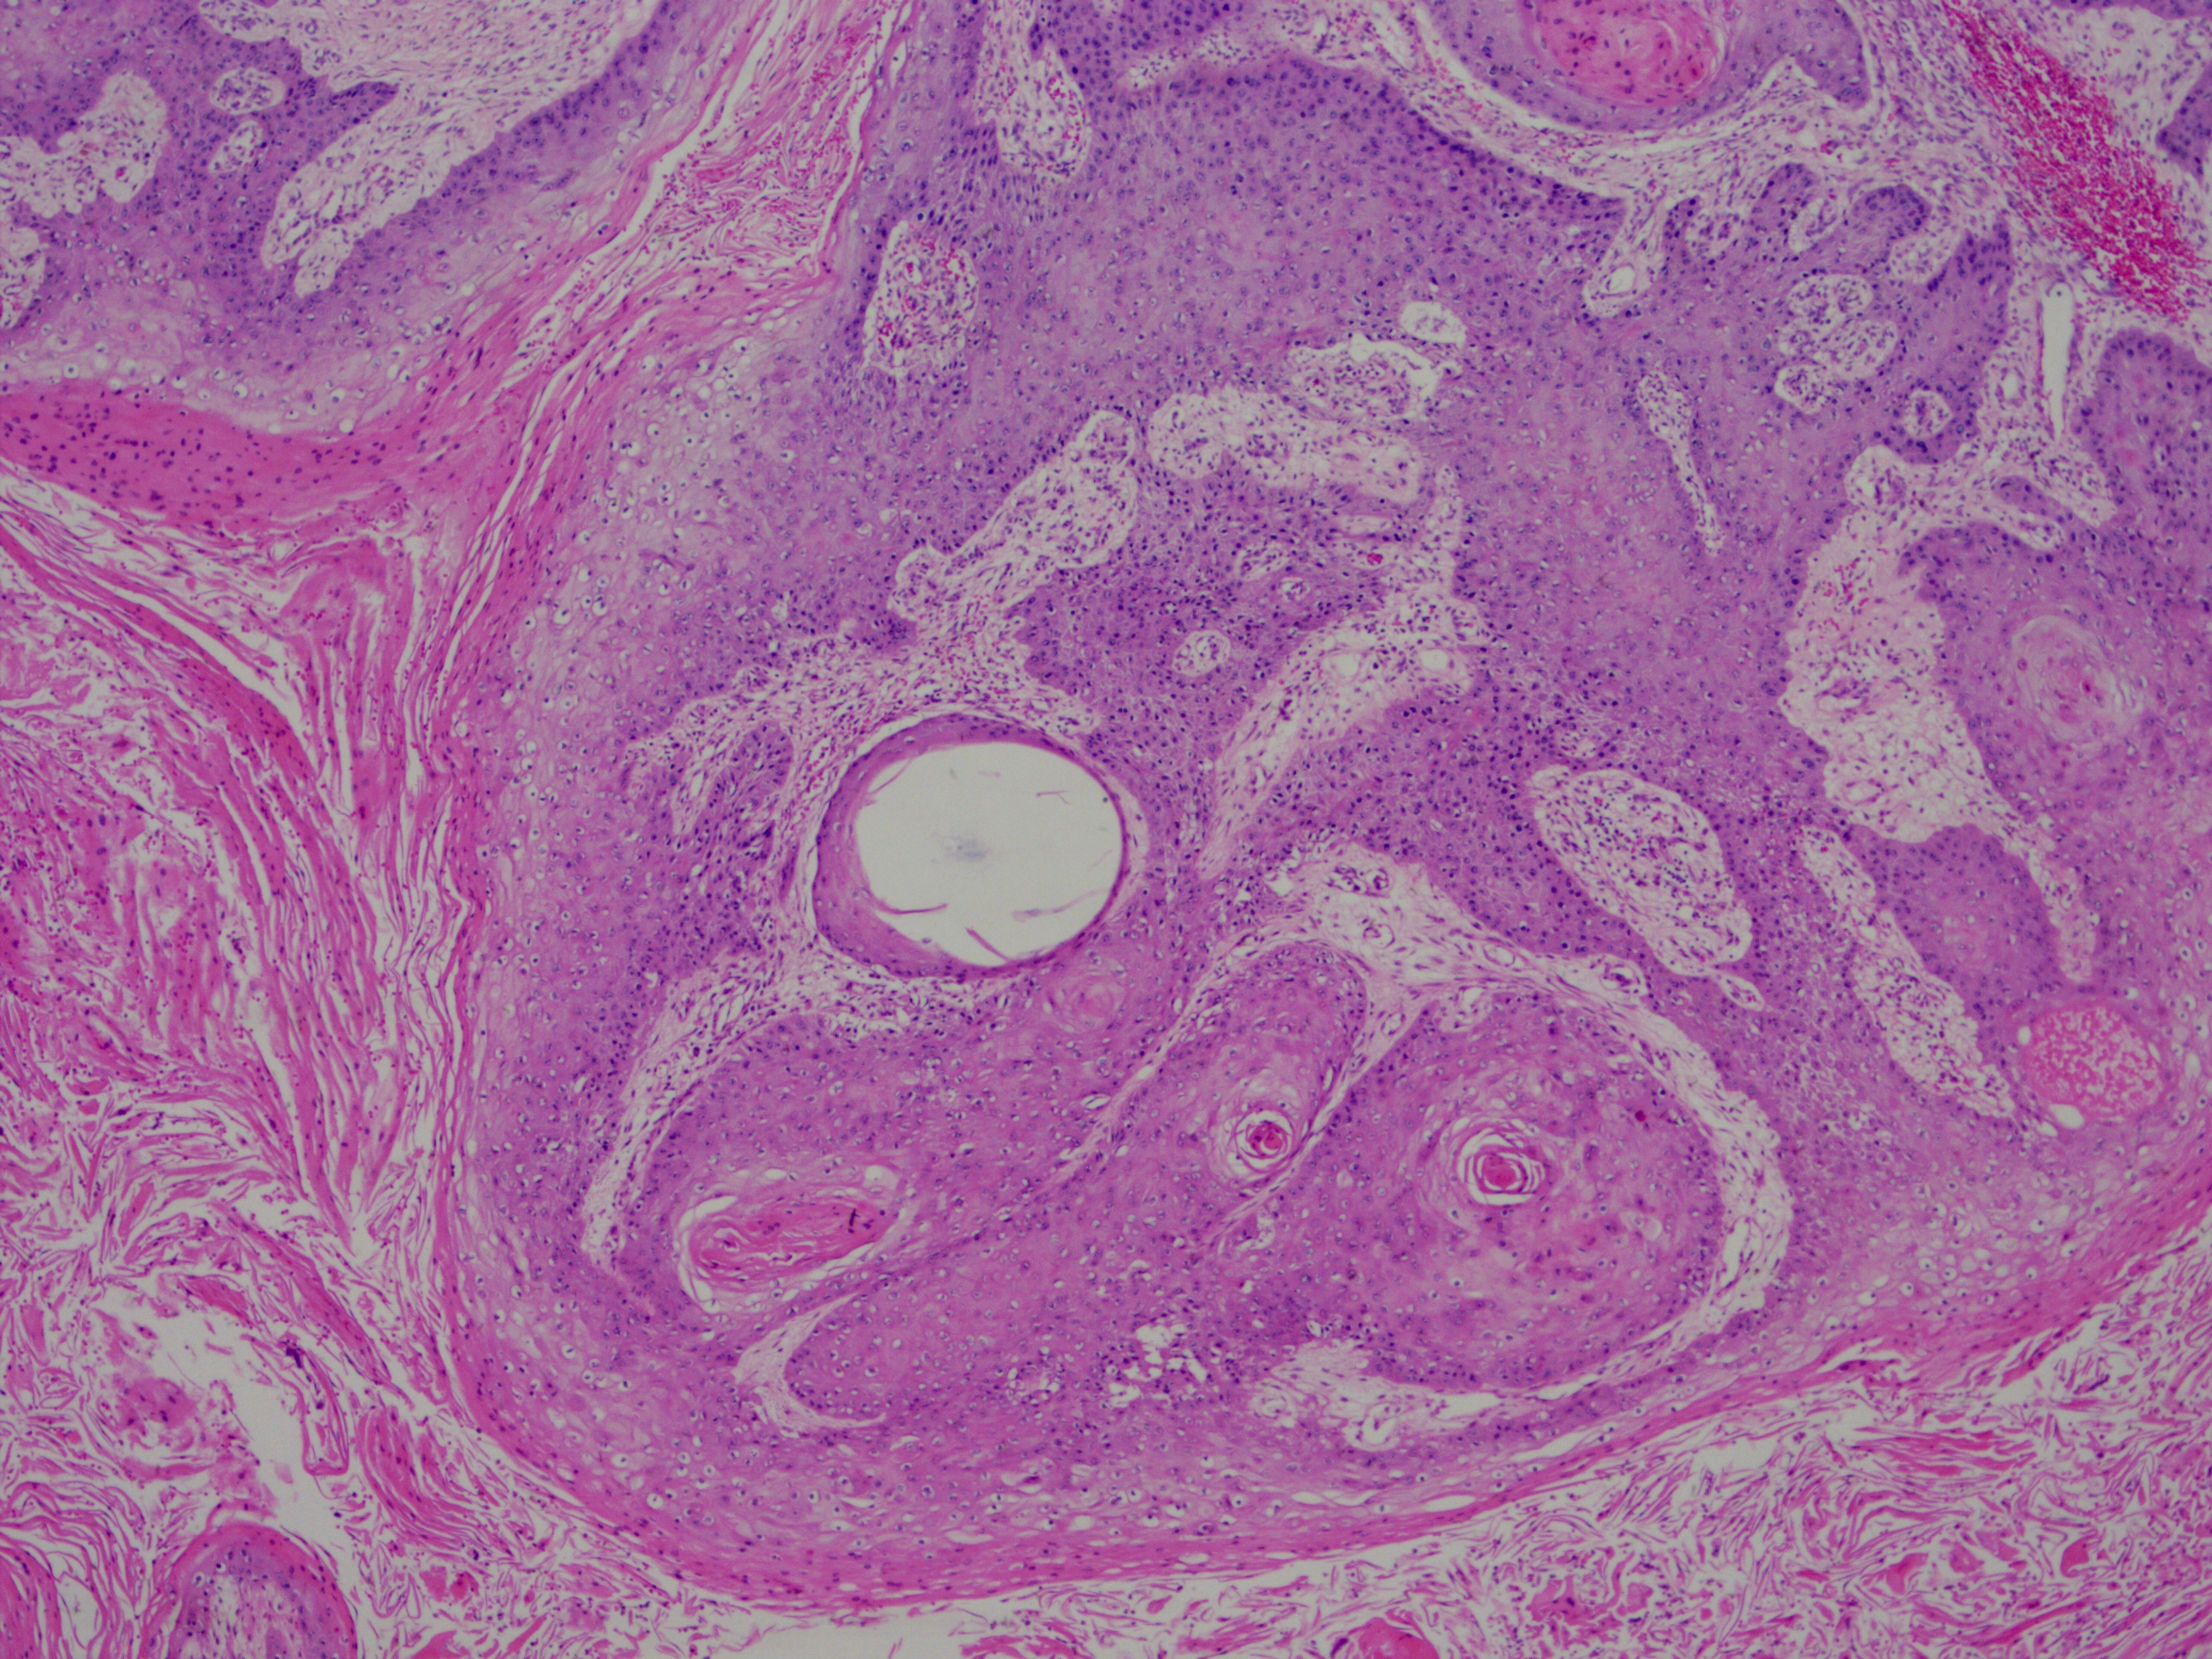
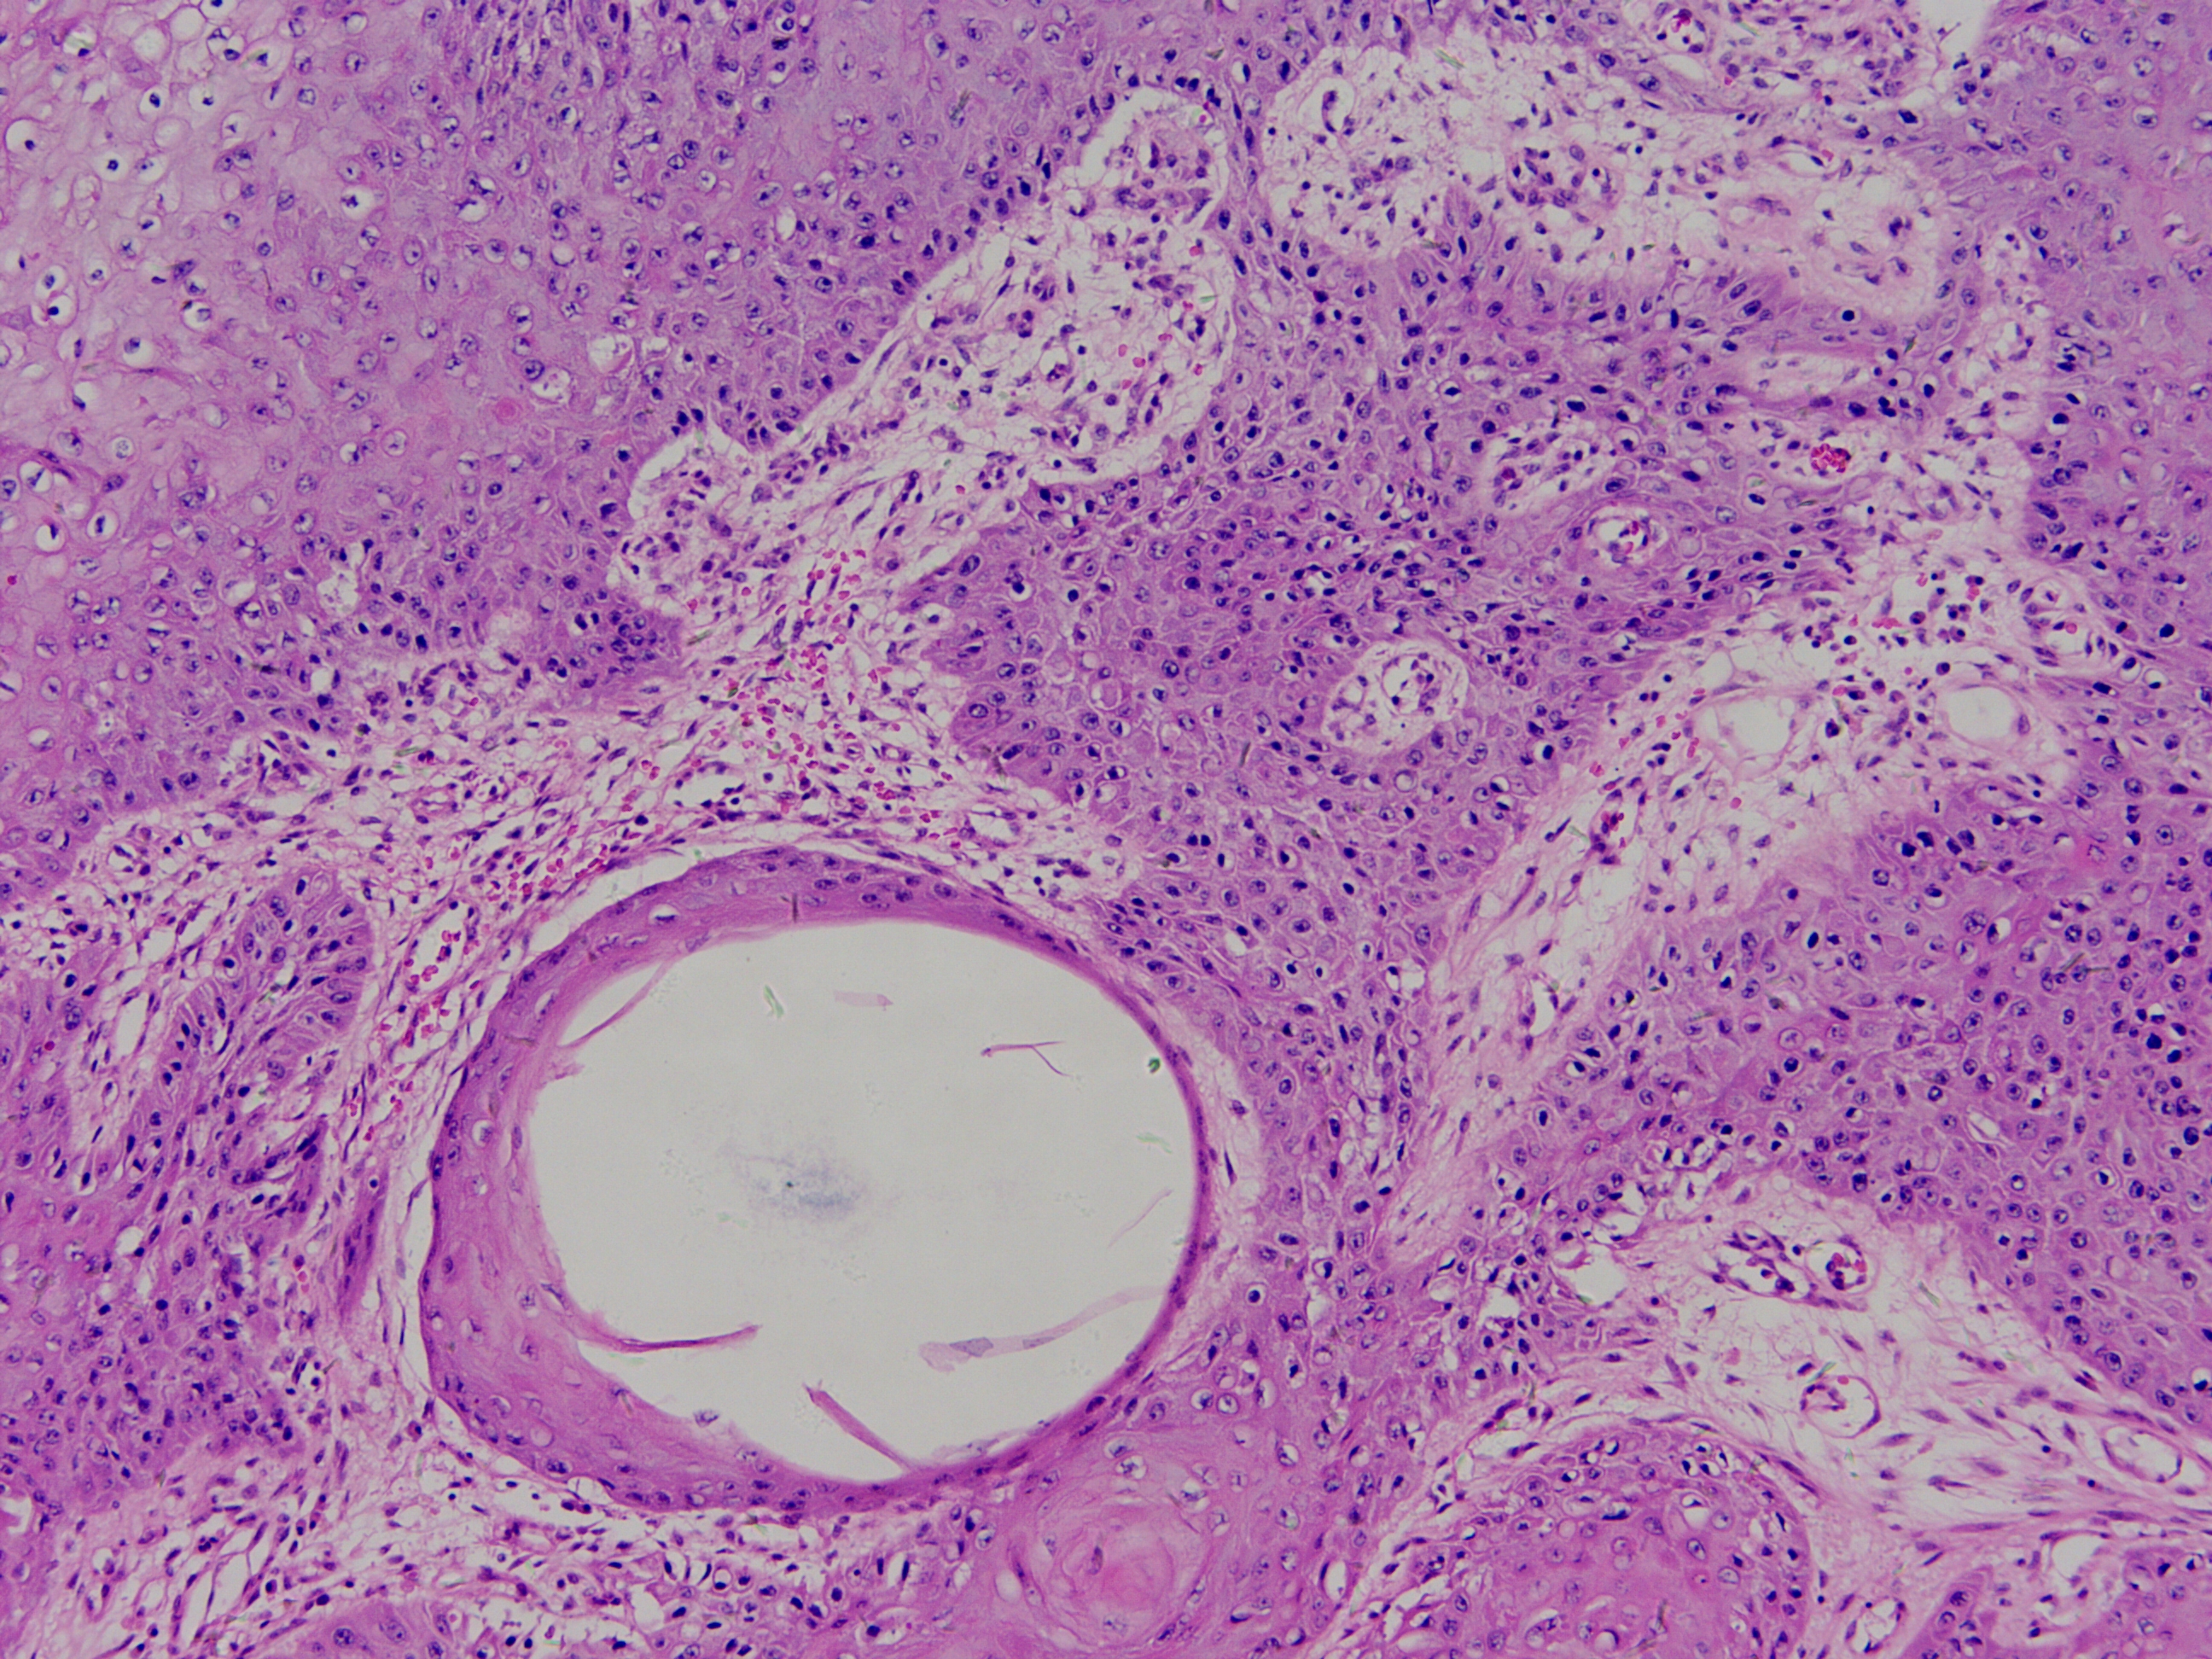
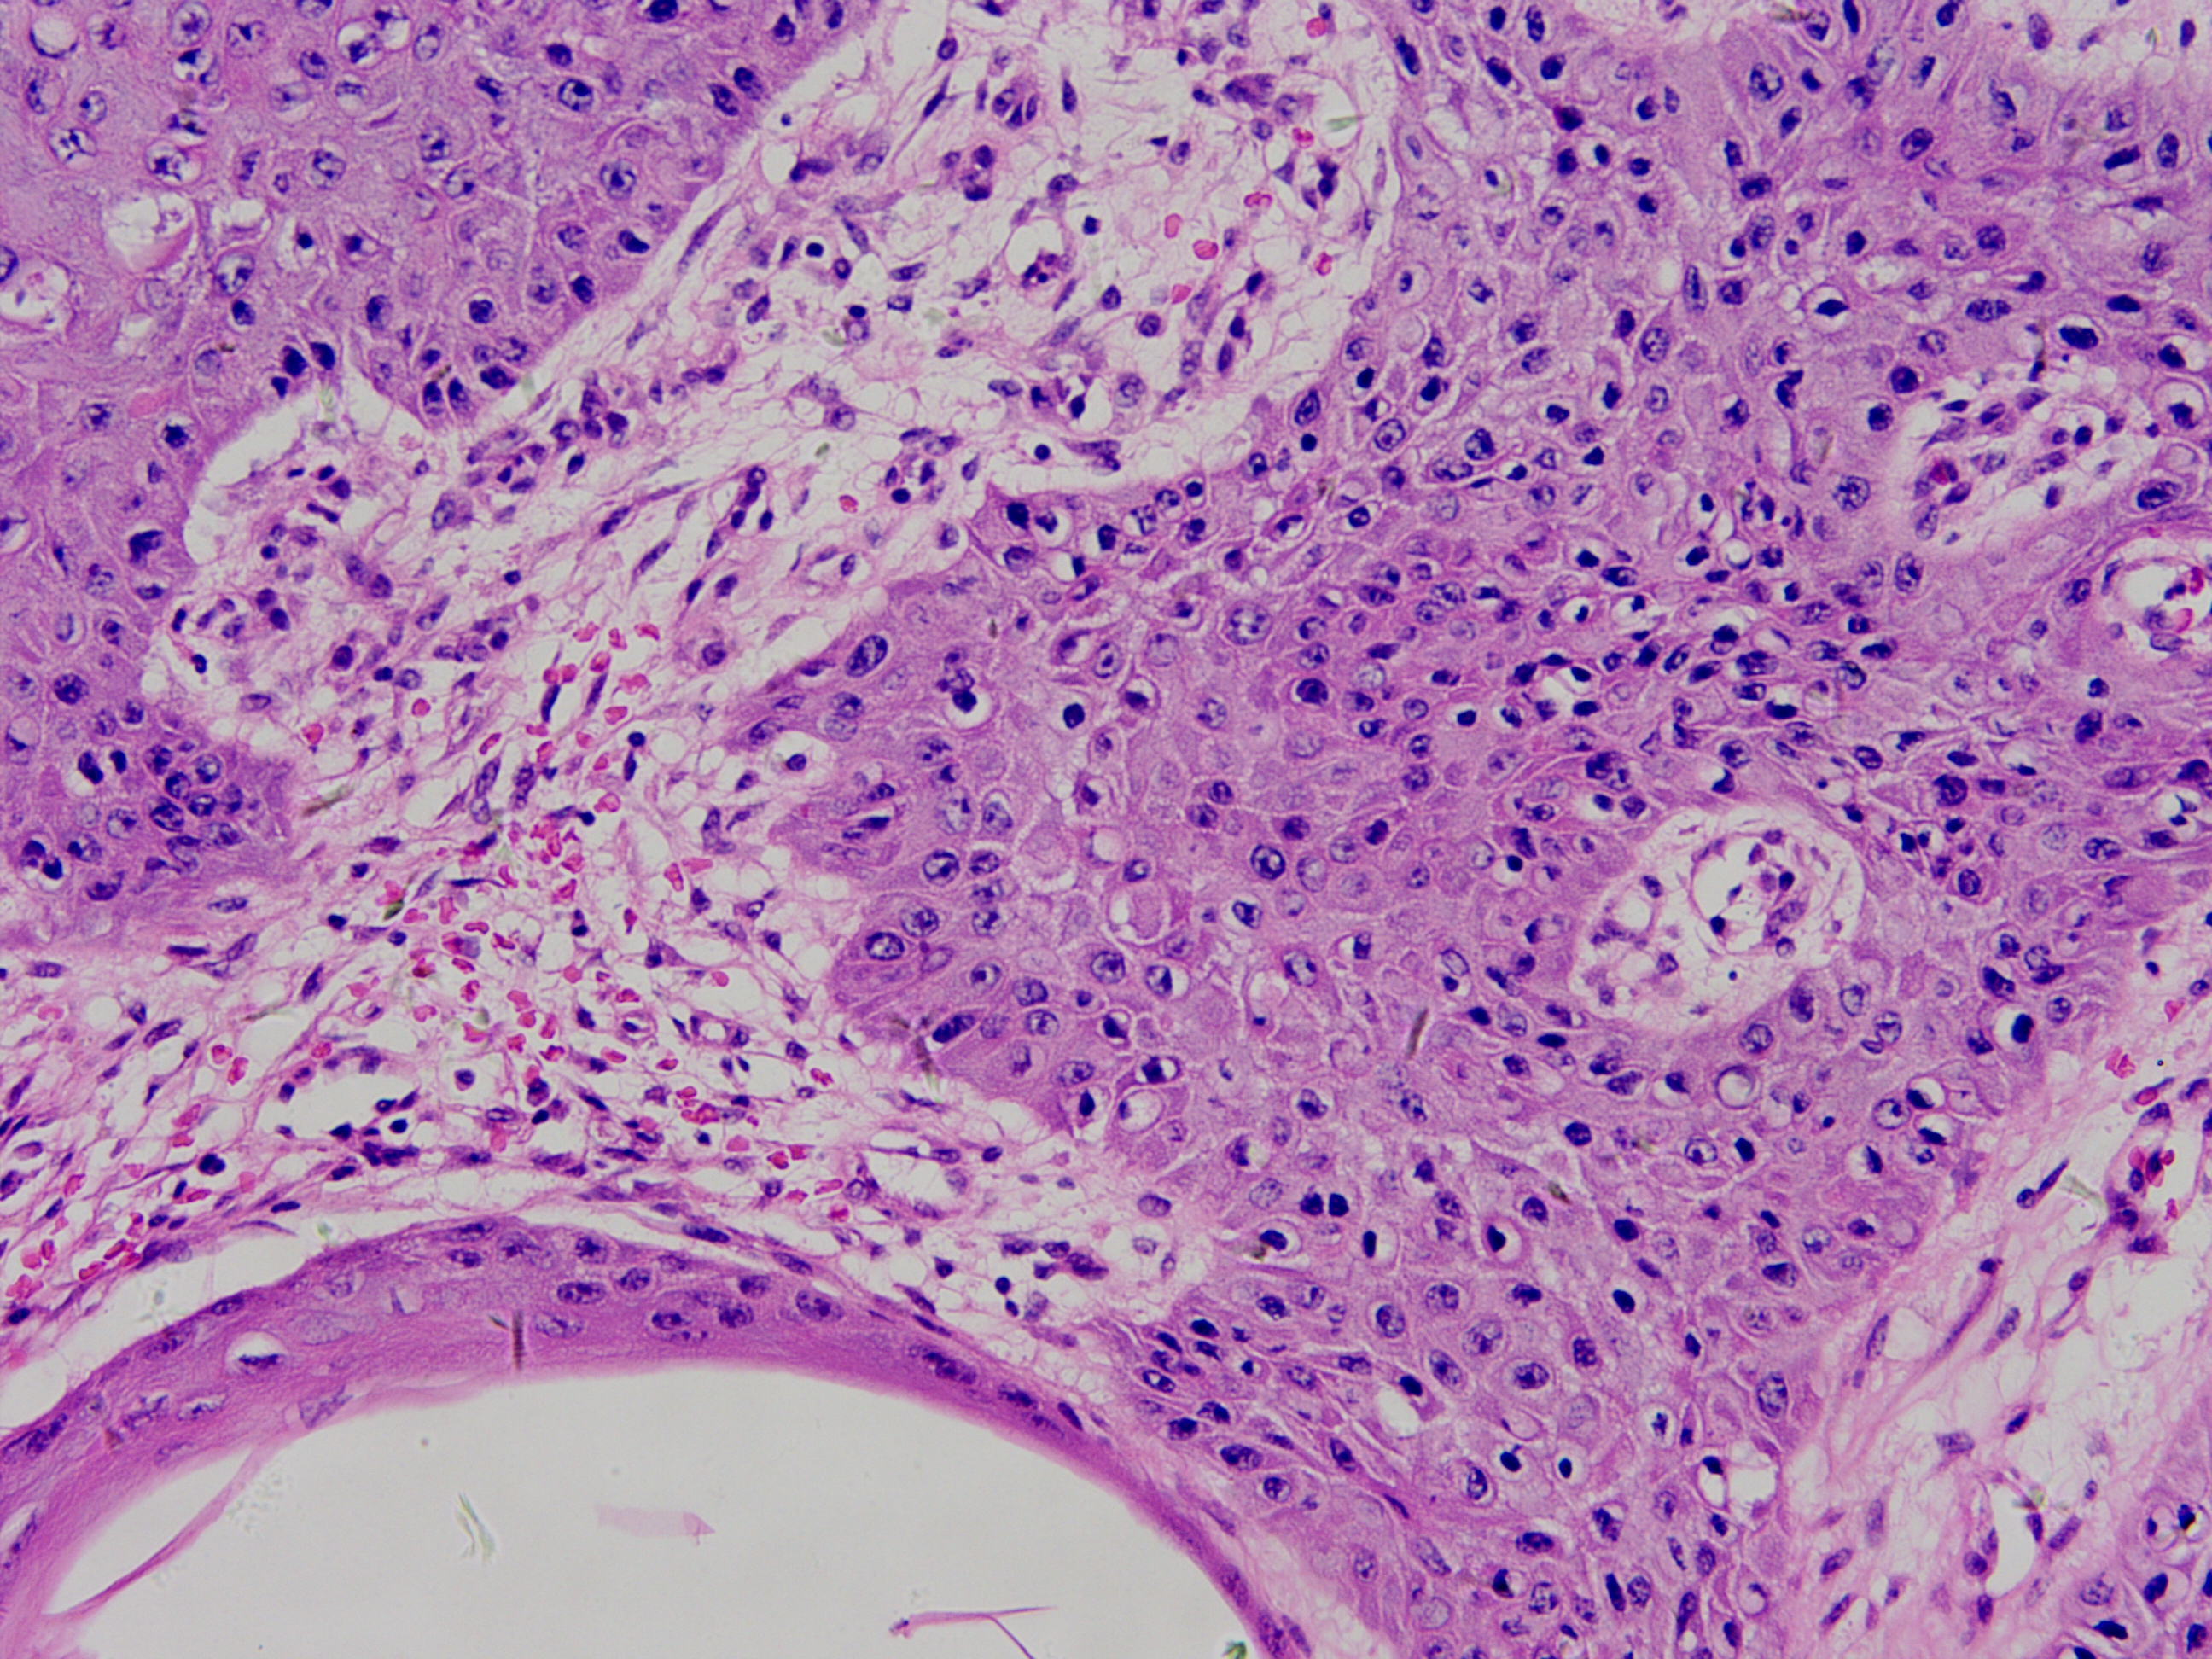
Hematoxylin and eosin section from the tongue, with the central part of the tumor photographed through the microscope at original magnifications of x40, x100 and x200, in that order.
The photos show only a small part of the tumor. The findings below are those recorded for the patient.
The patient's tumor was reported as oral squamous cell carcinoma, well differentiated. The record shows no perineural invasion, vascular invasion or regional lymph node metastasis. The resection margin was clear of tumor.